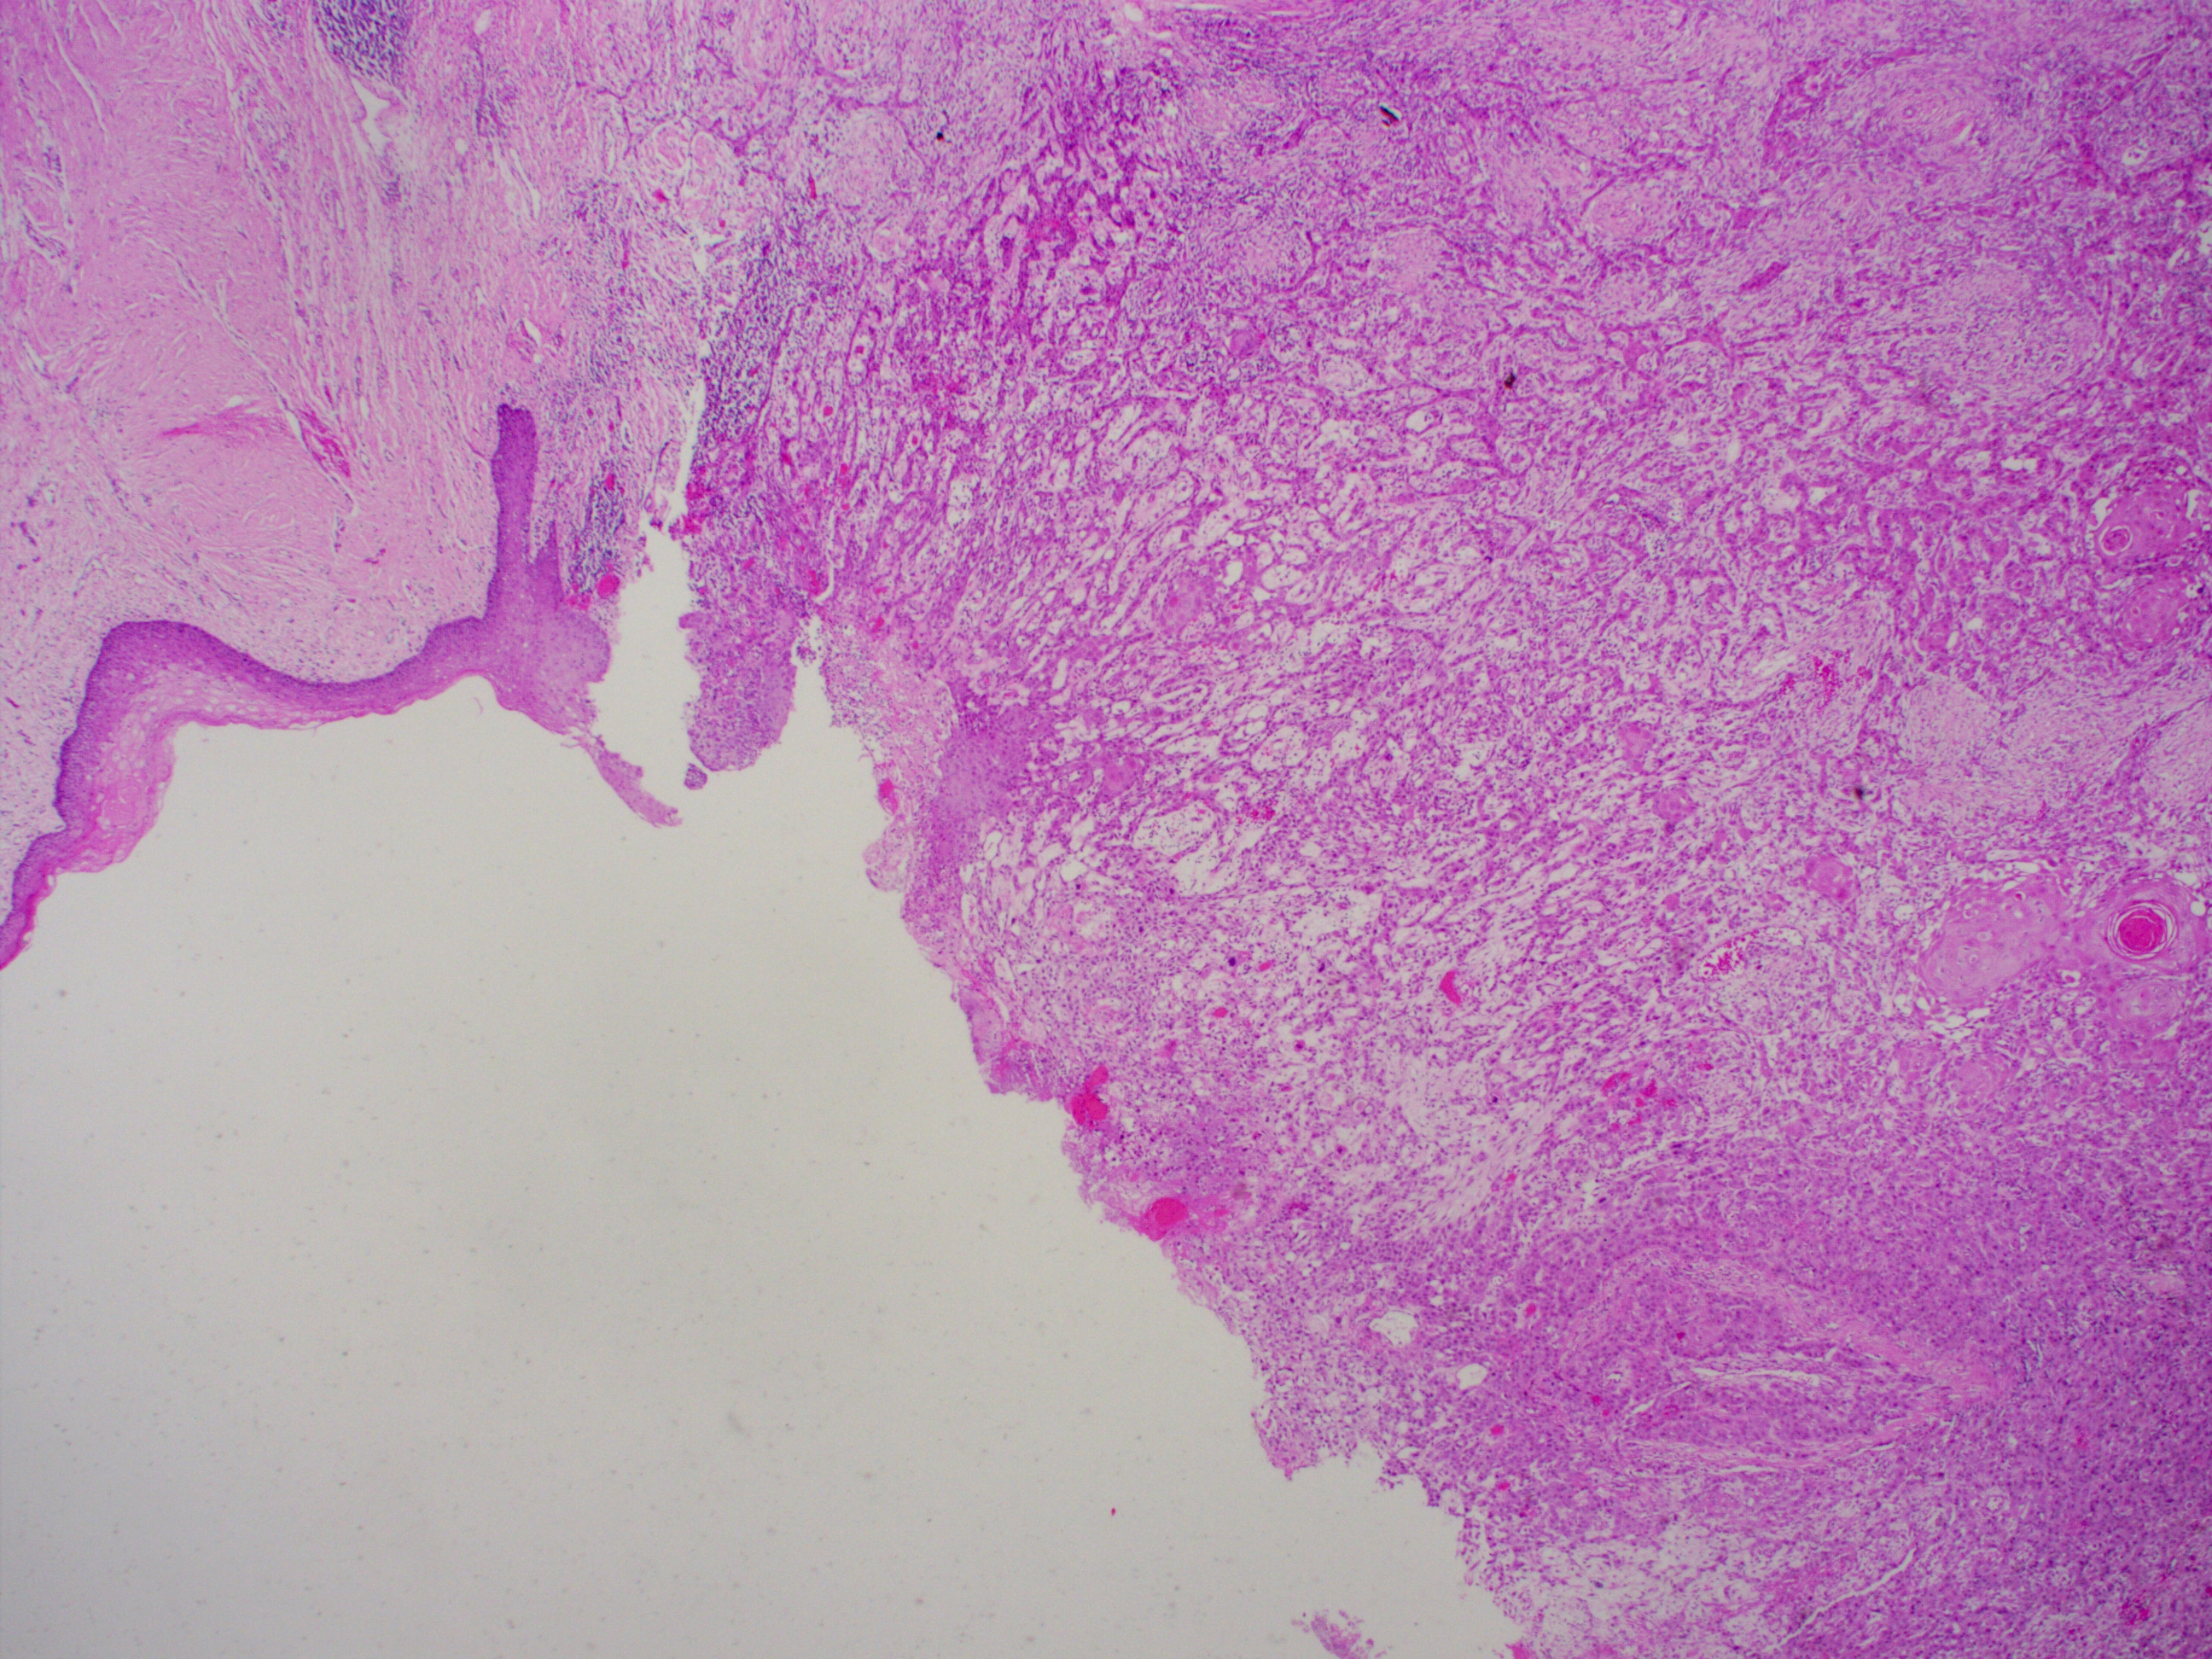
Above: 2x objective.
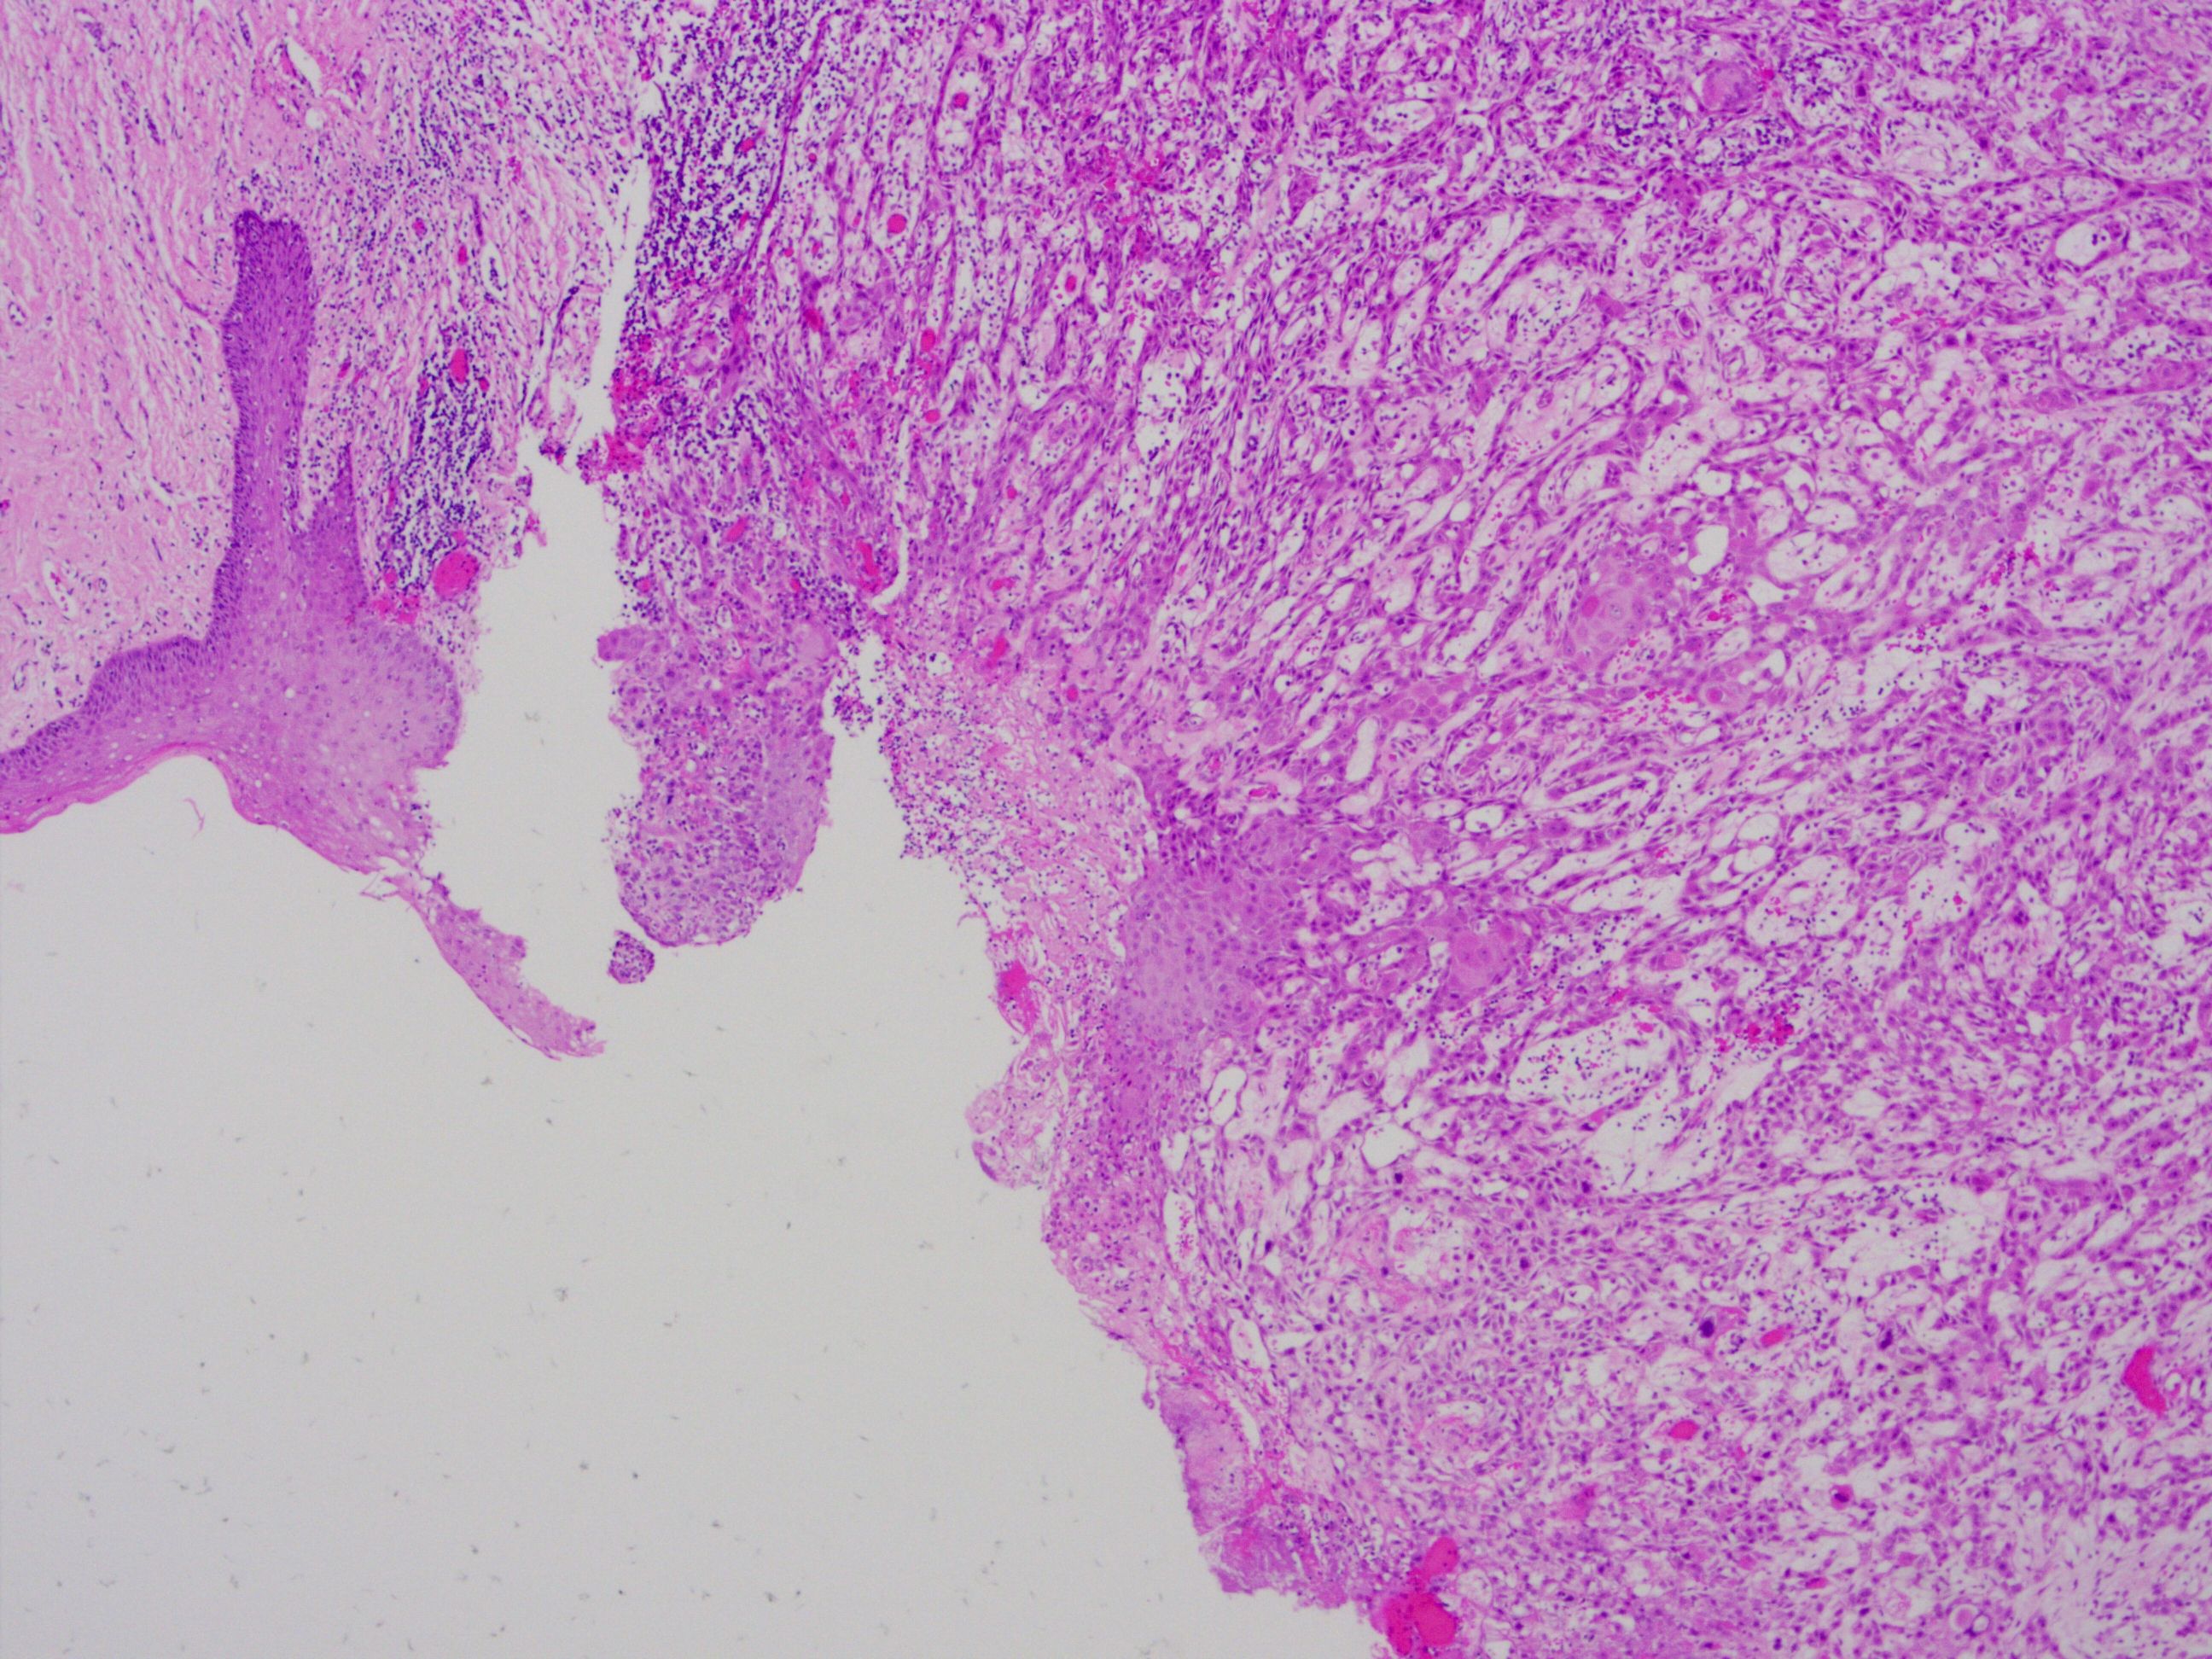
Above: 4x objective.
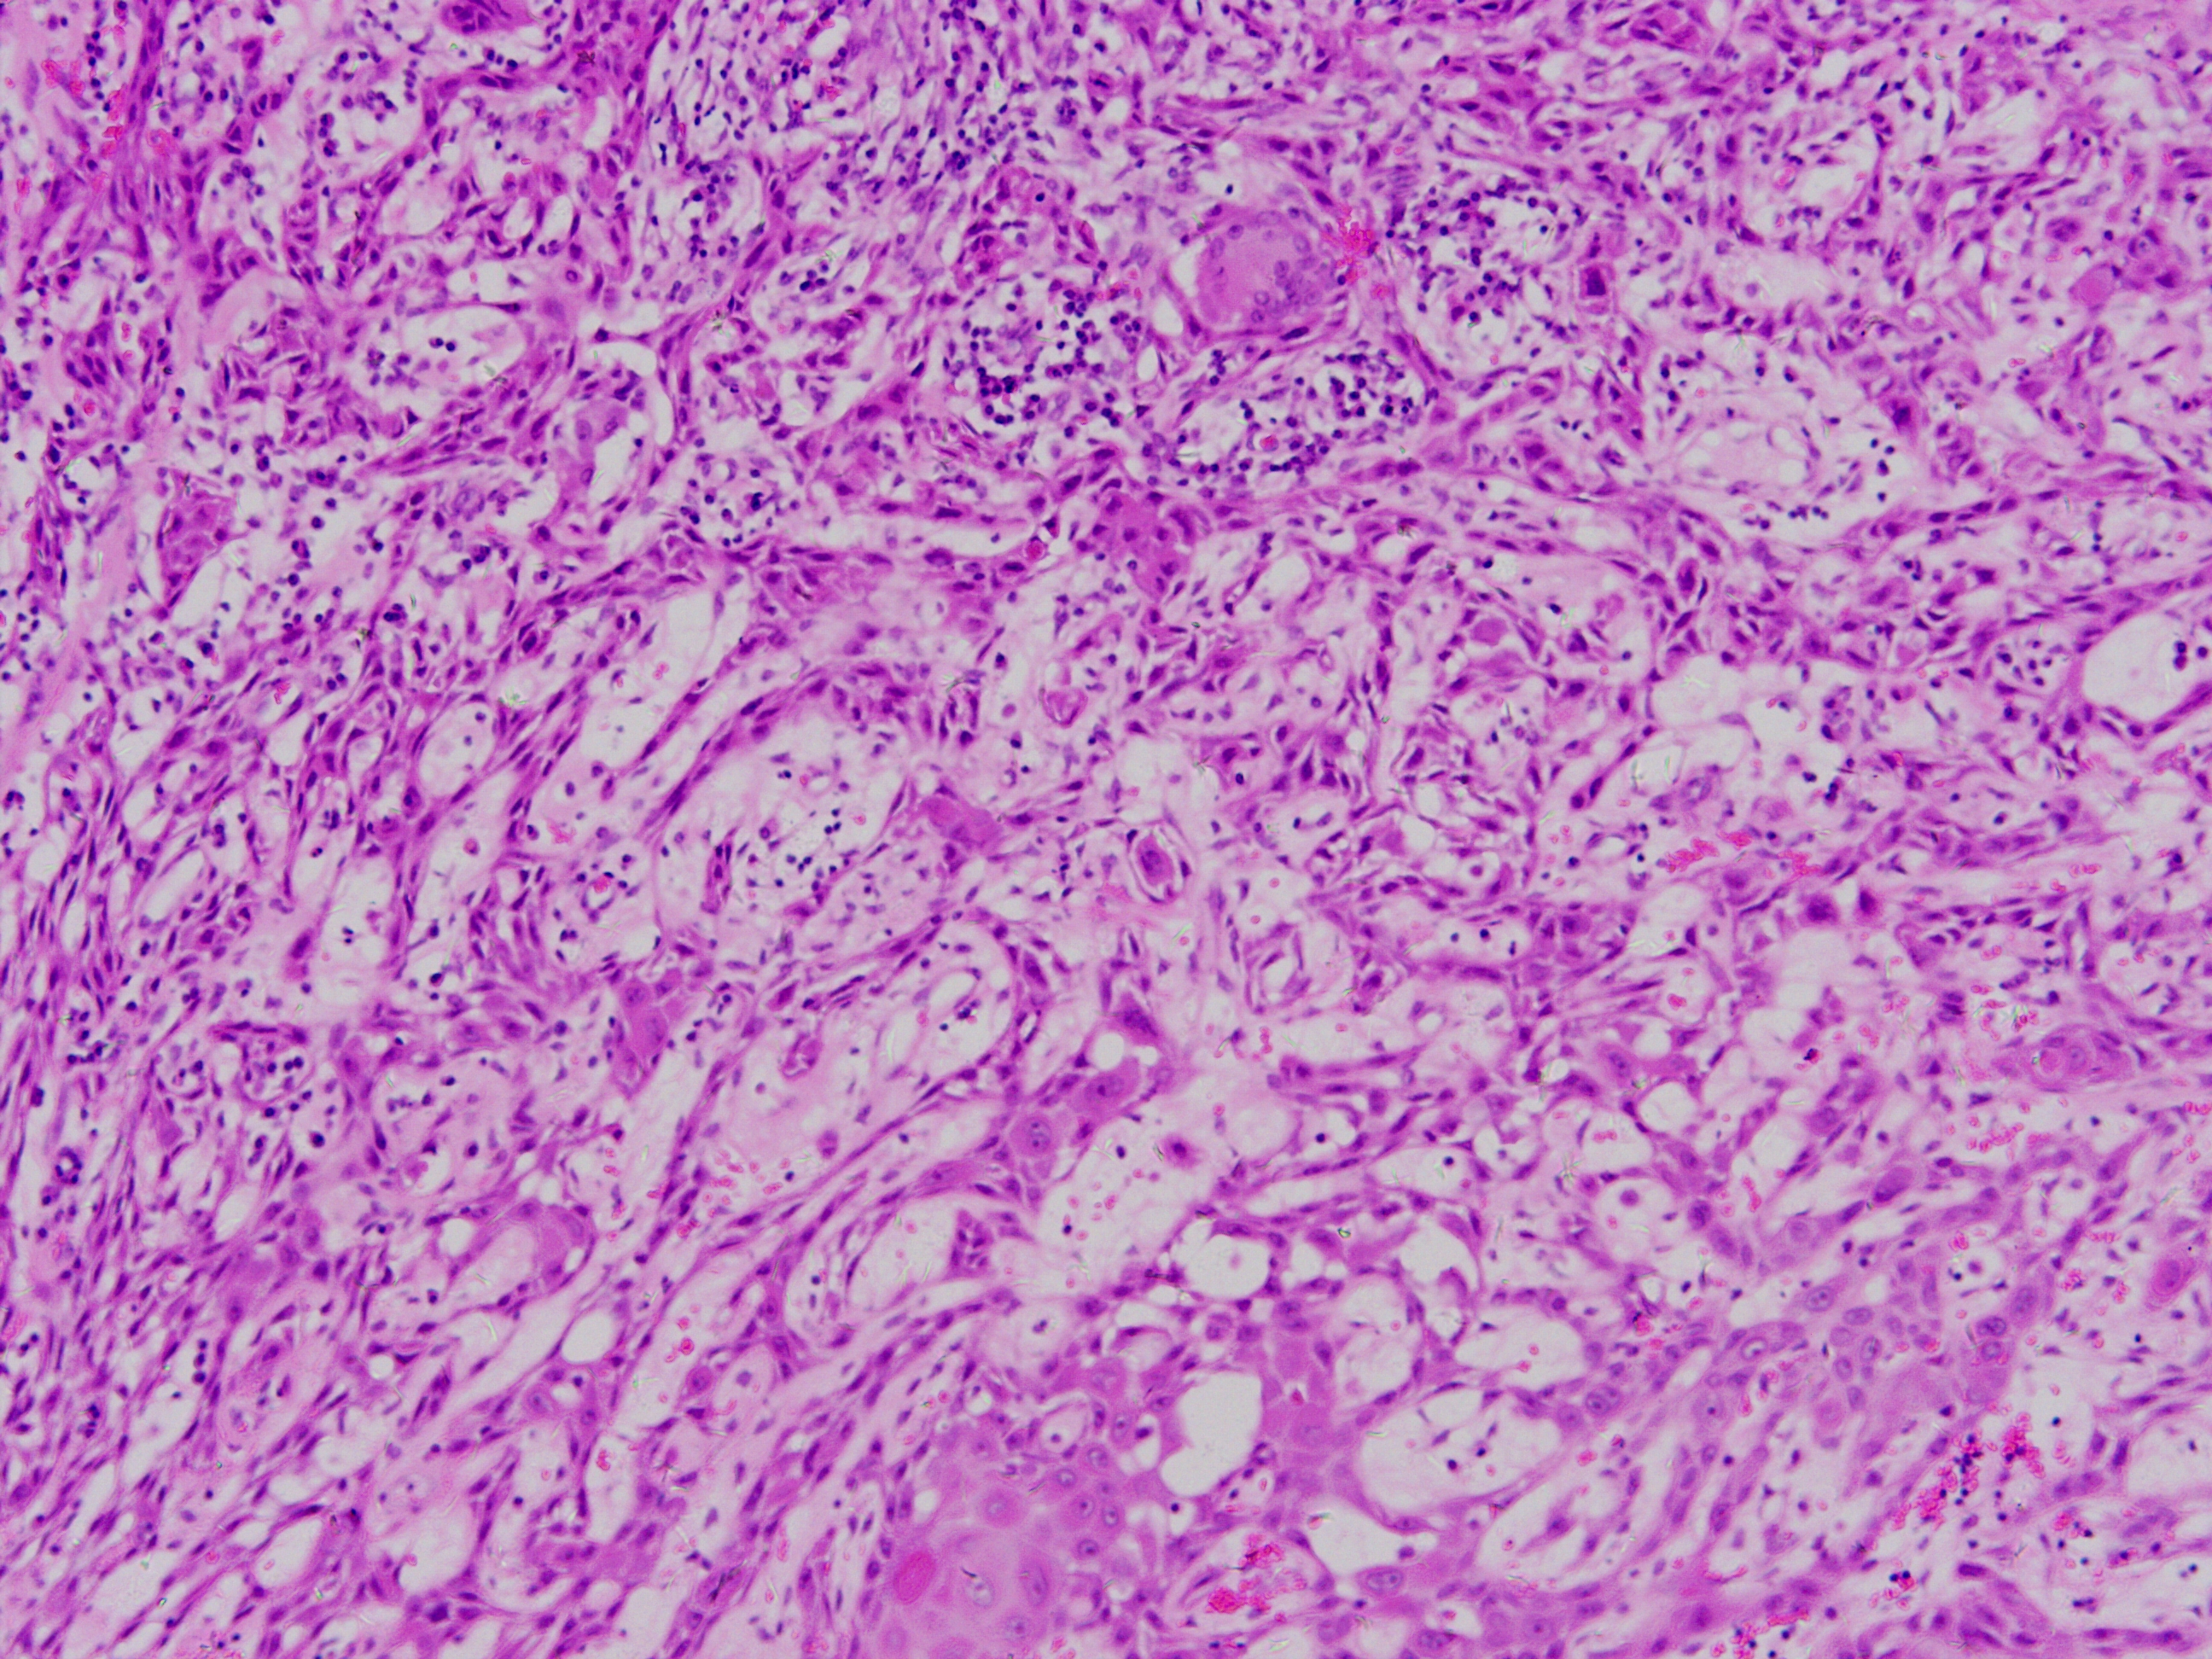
Above: 10x objective.
Light microscopy, hematoxylin and eosin stain, tissue from the gingiva or jaw. In view is the tumor.
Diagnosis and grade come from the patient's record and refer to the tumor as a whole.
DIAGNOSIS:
Squamous cell carcinoma, moderately differentiated.